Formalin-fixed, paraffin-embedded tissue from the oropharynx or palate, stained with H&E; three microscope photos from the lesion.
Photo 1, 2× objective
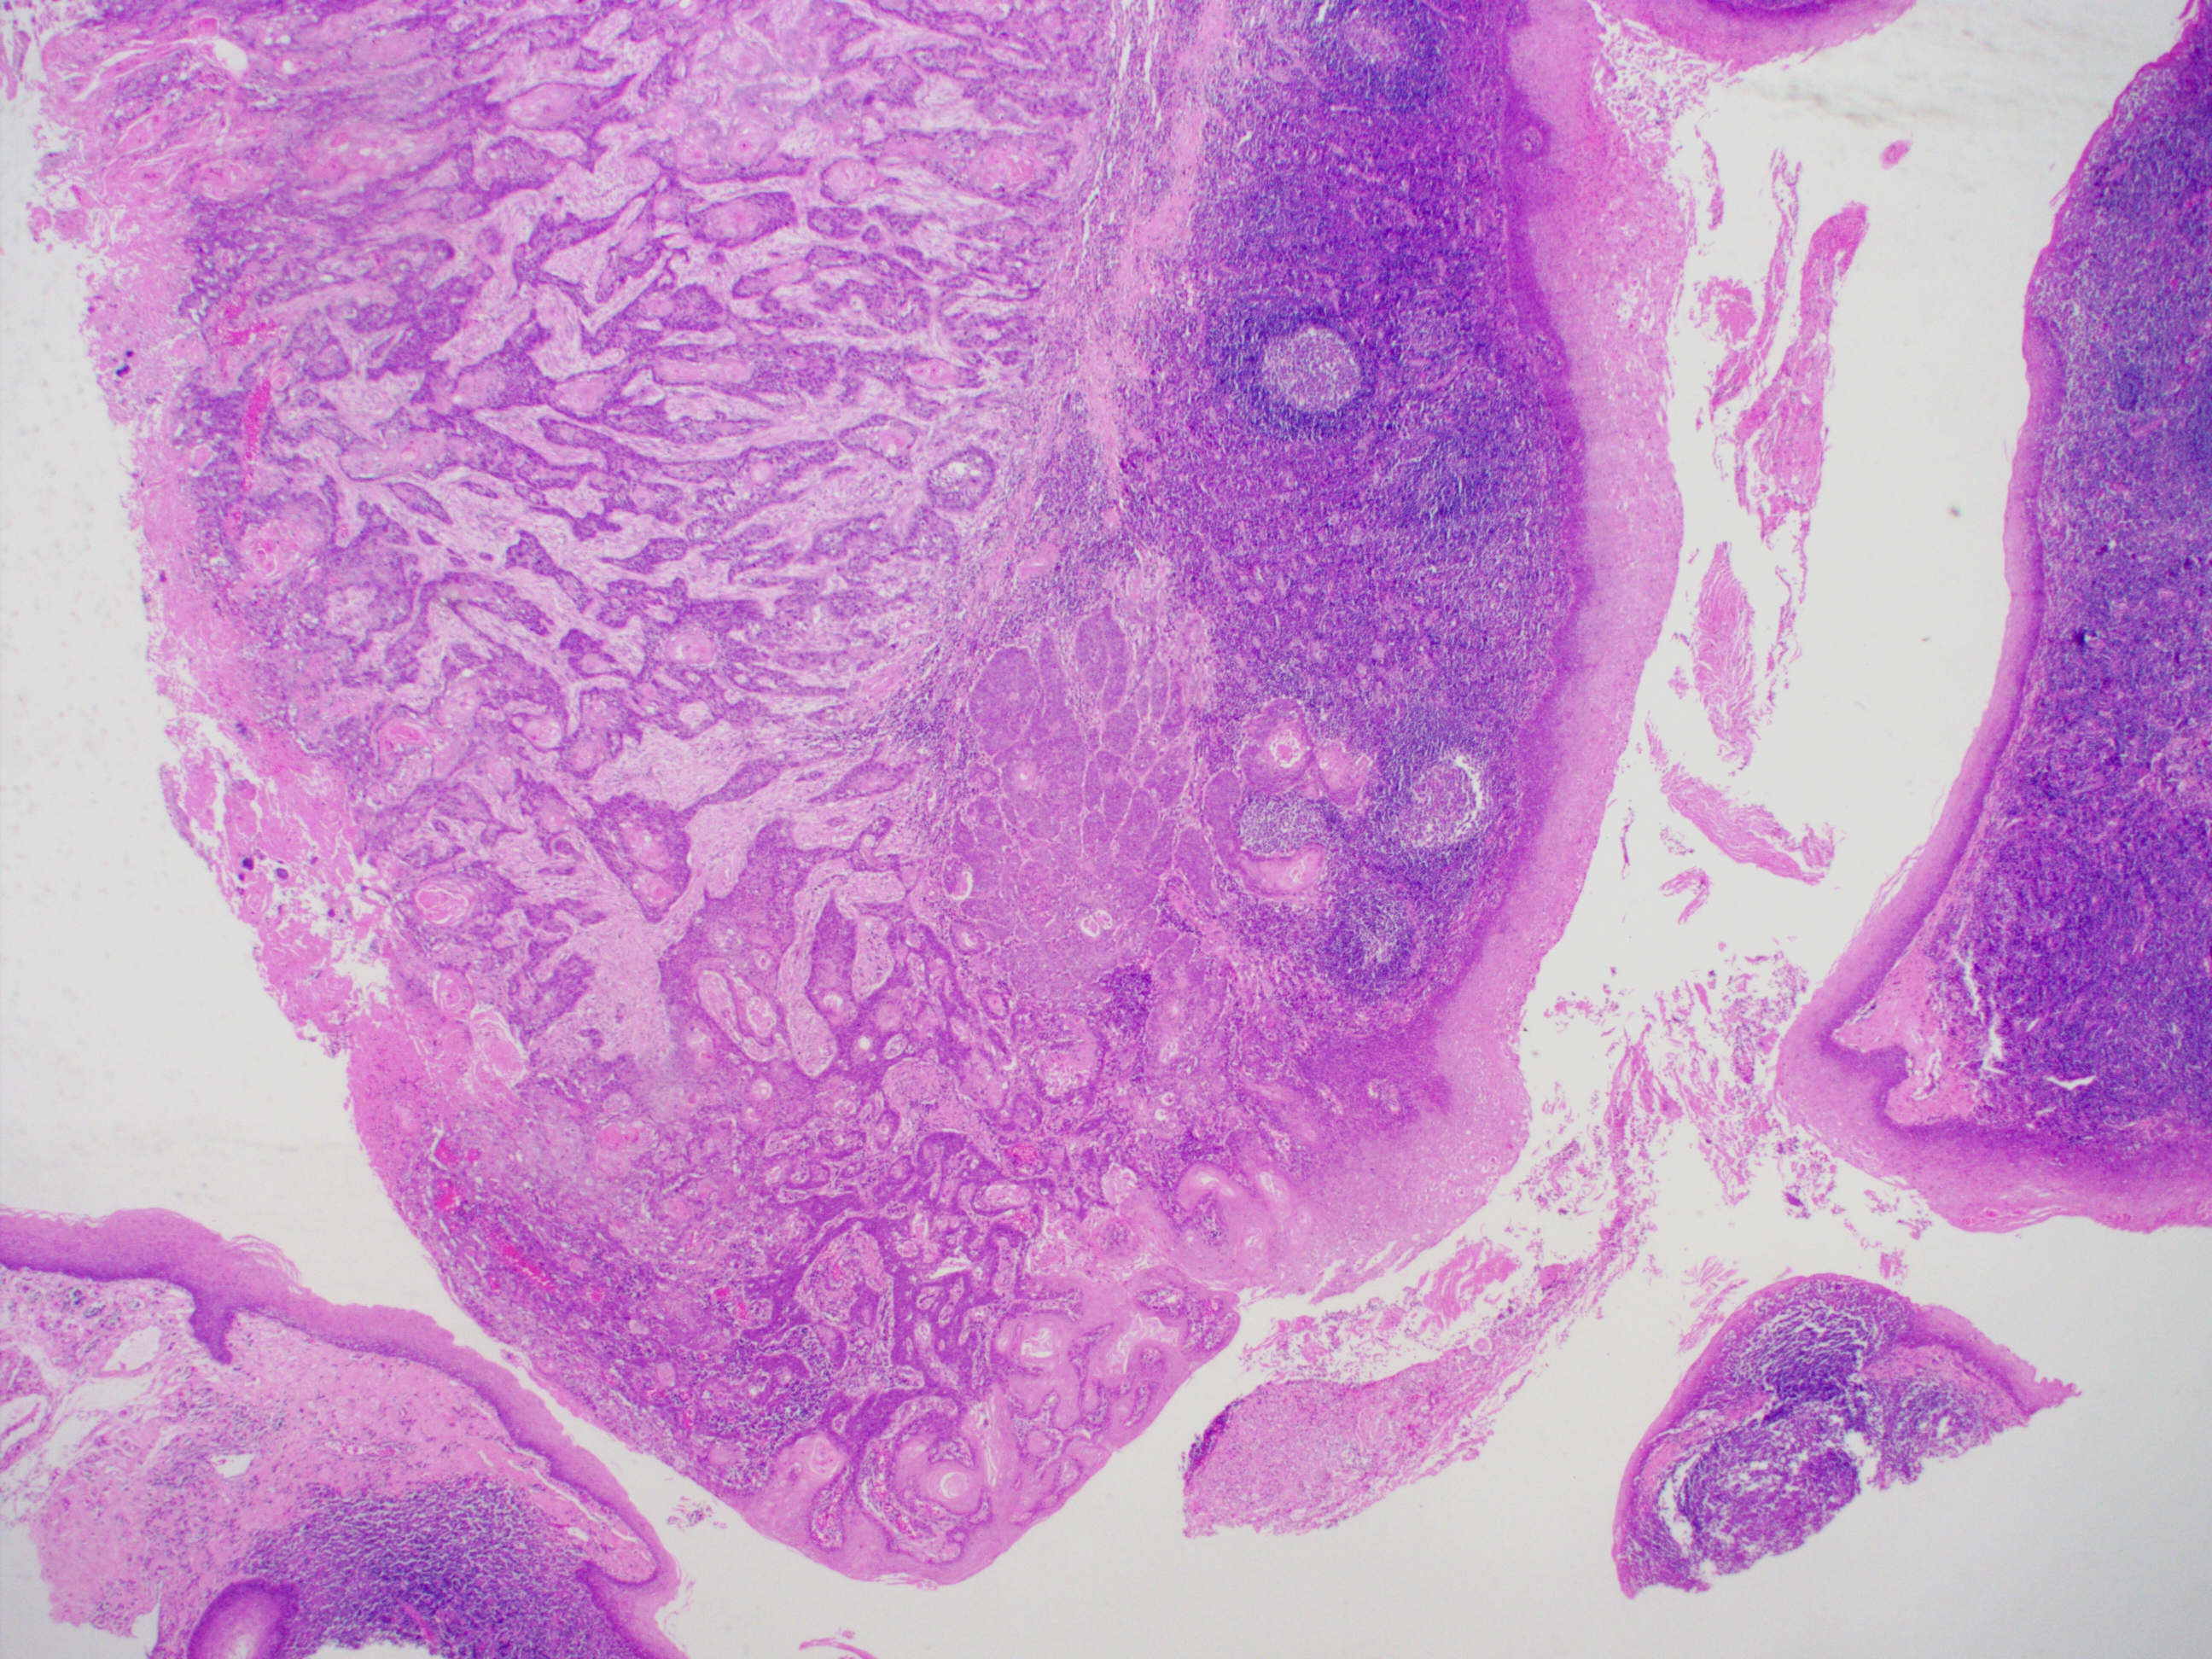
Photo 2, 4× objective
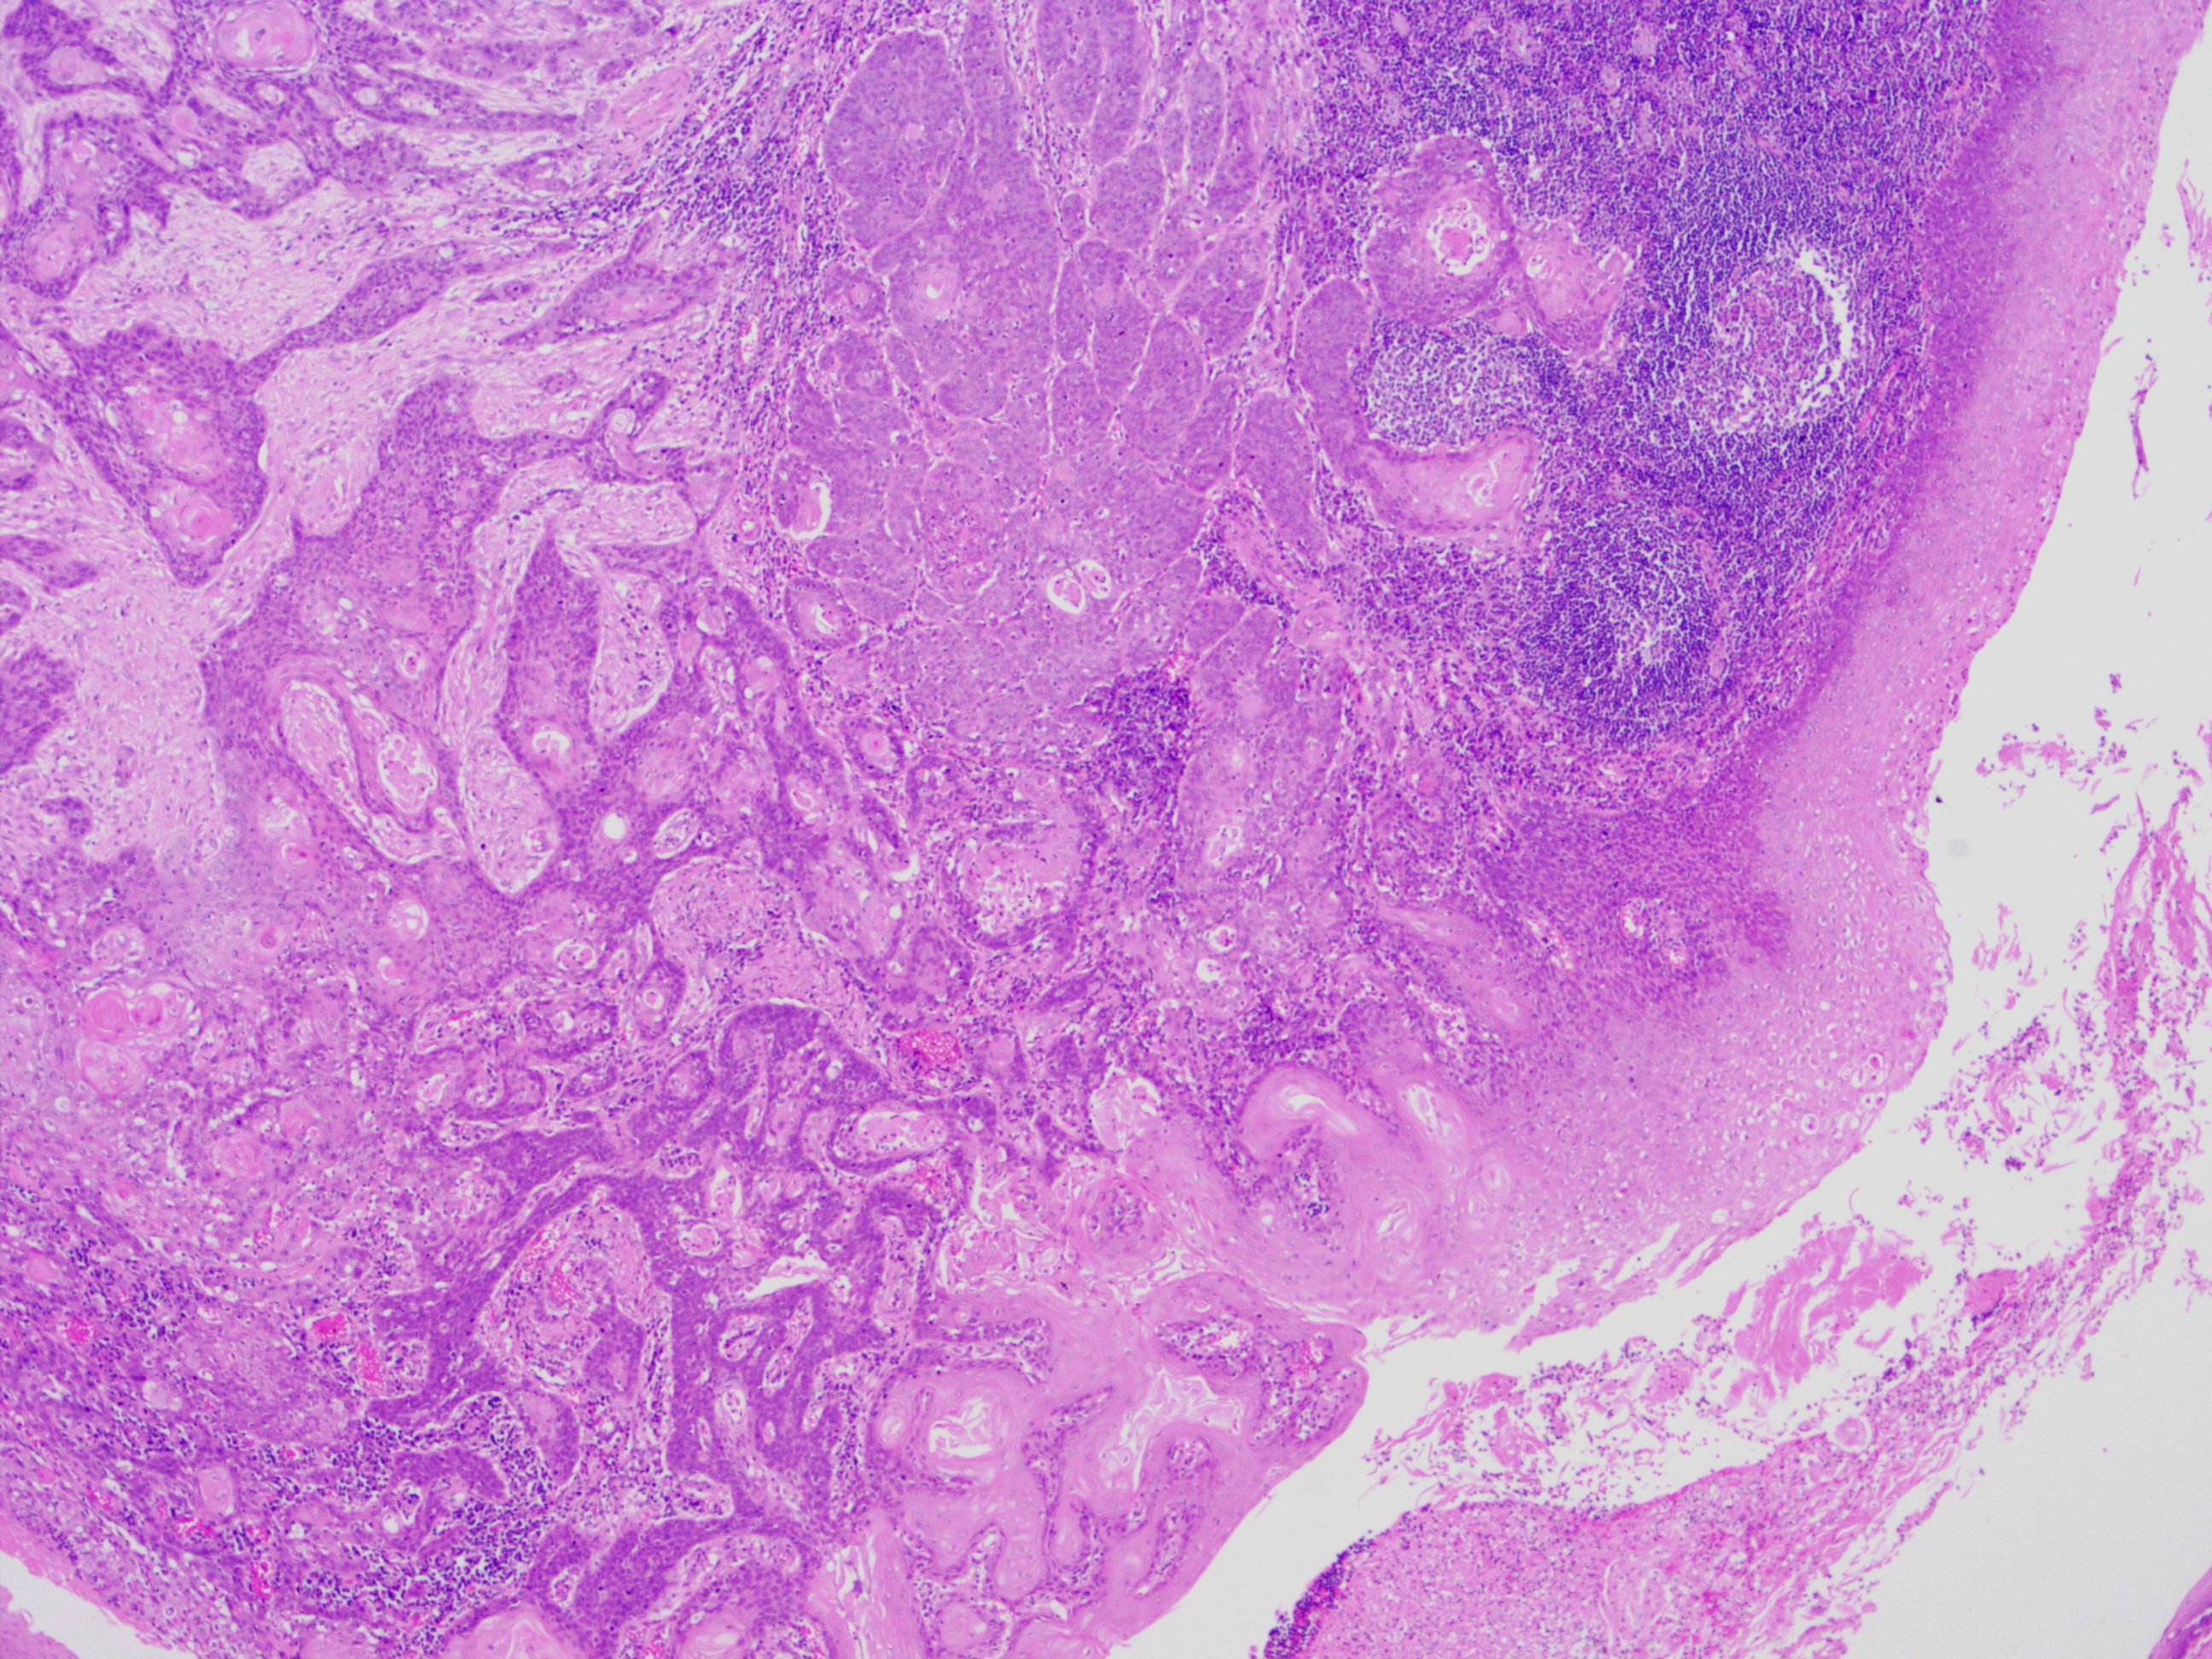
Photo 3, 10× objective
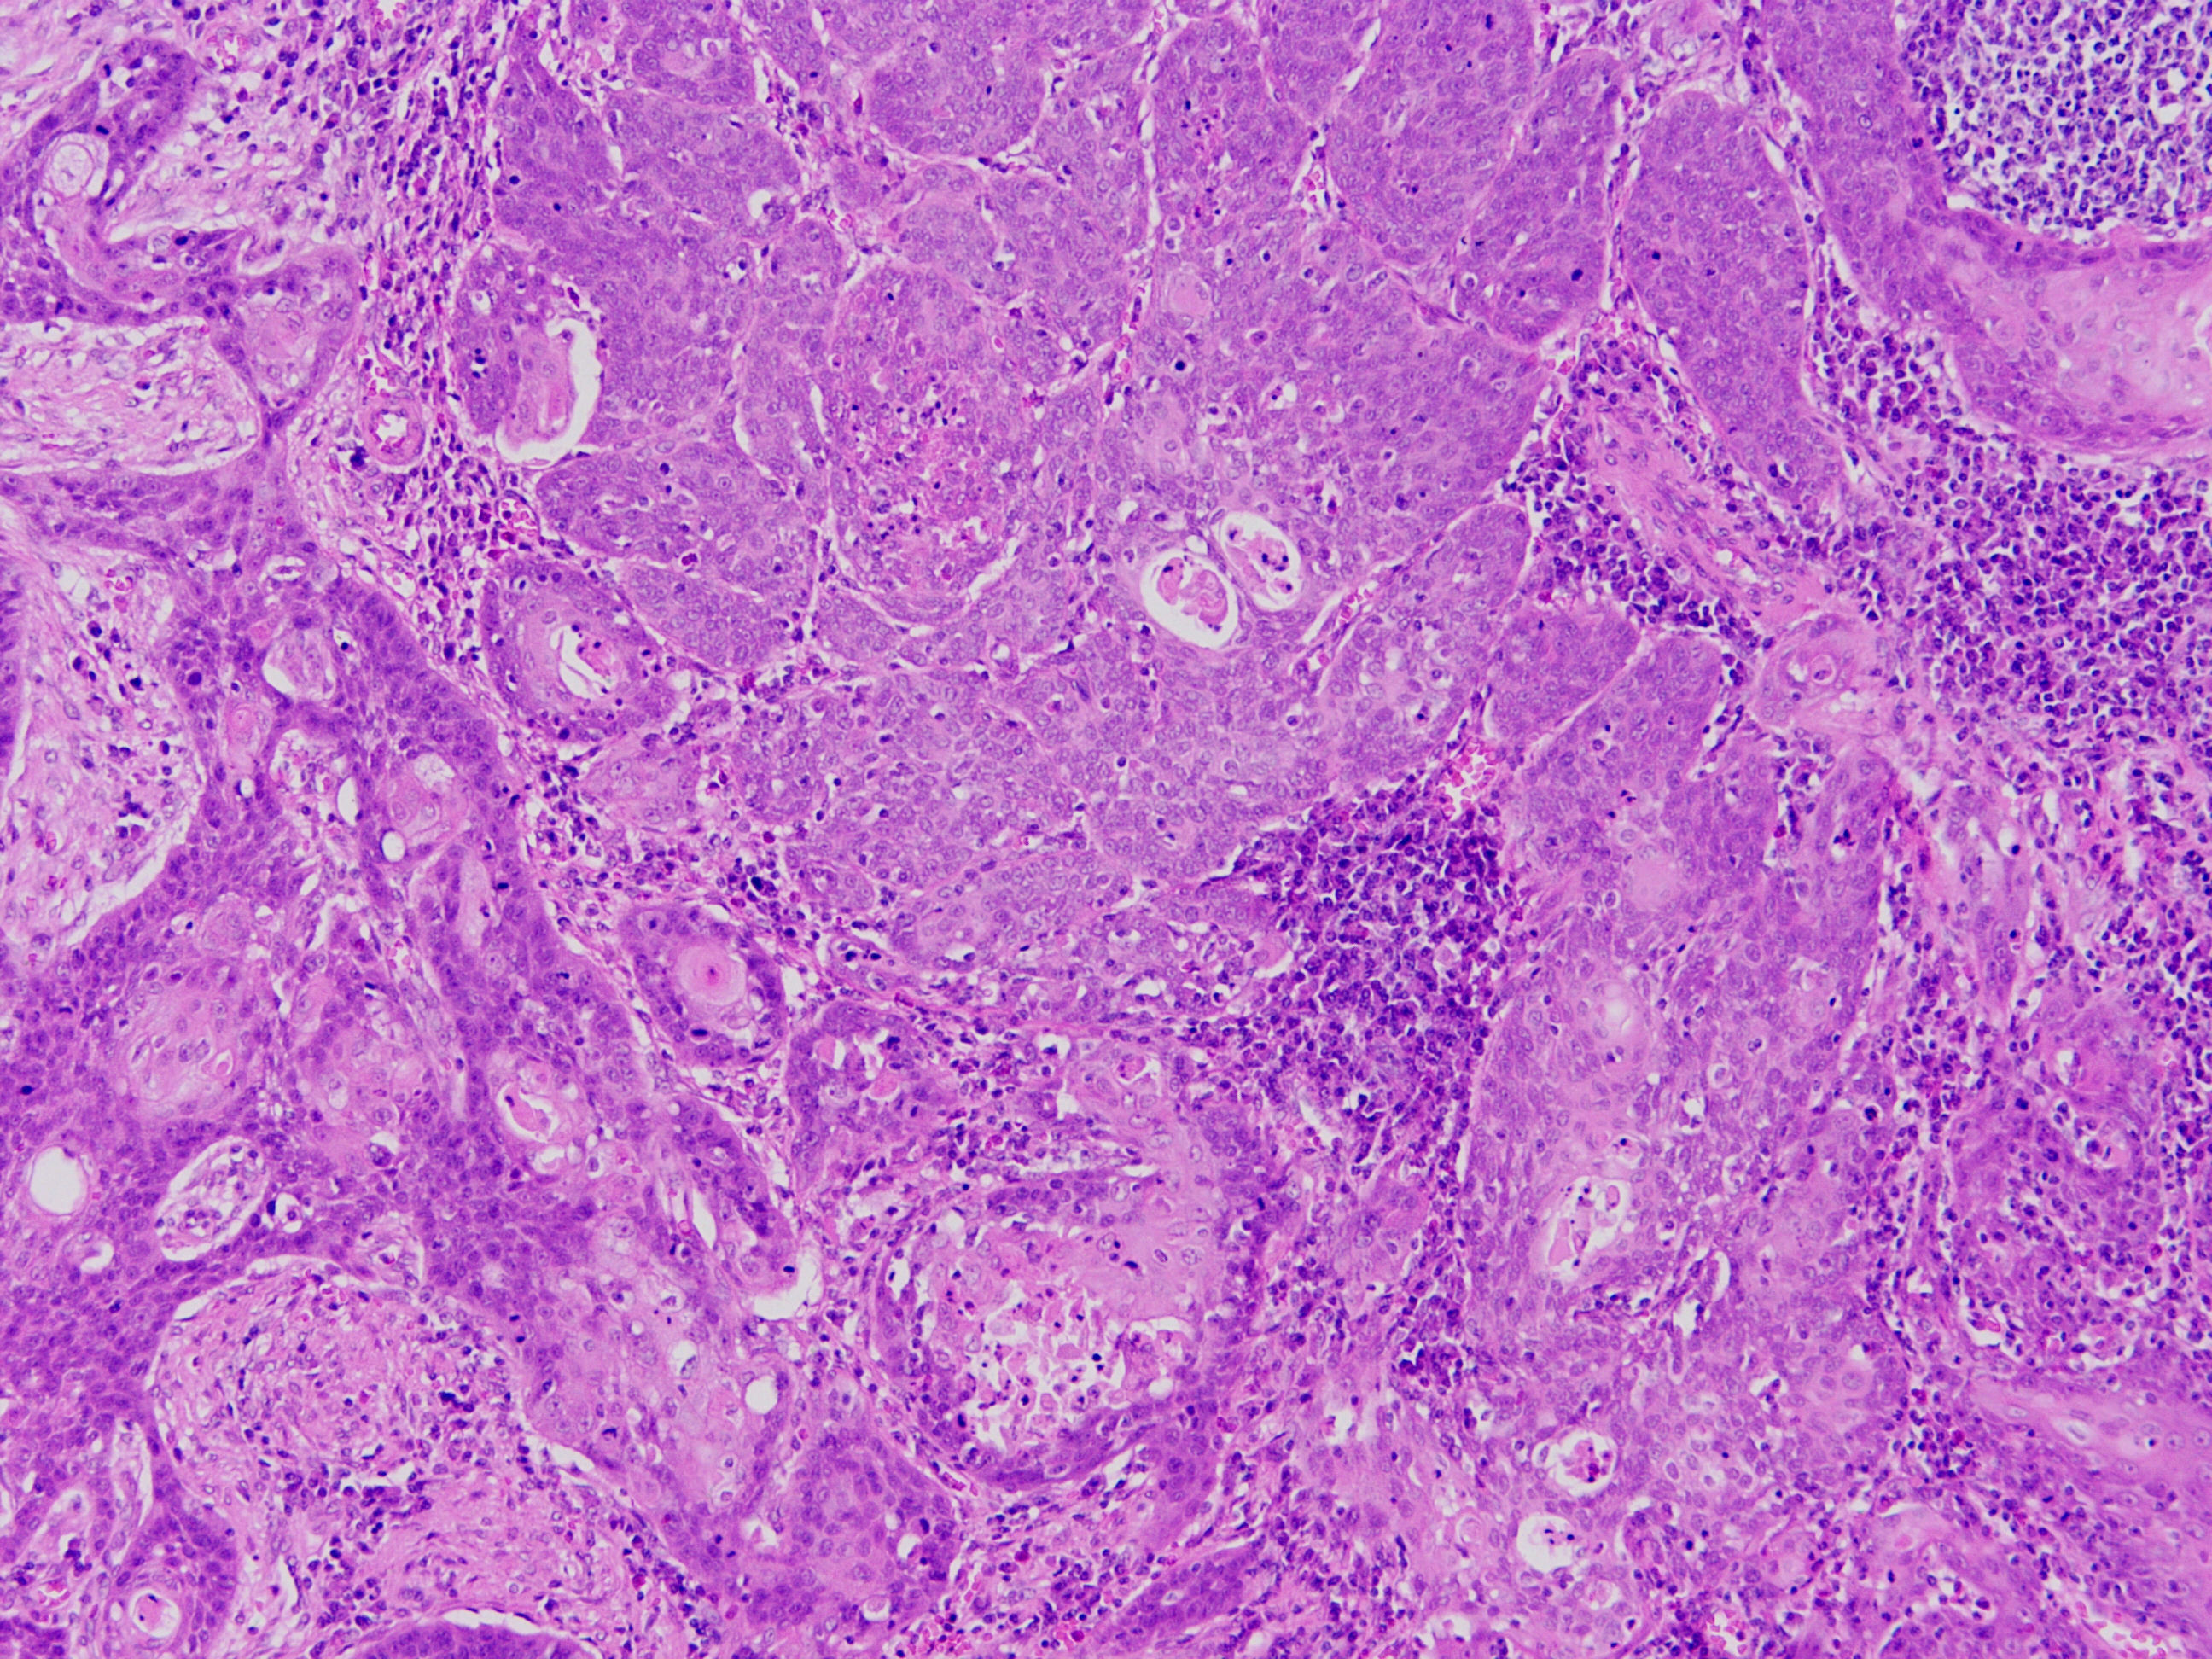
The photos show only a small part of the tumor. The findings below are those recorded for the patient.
Pathology gave a diagnosis of well differentiated squamous cell carcinoma of the oropharynx or palate. No evidence of vascular invasion, perineural invasion (PNI) or lymph node metastasis is recorded. The record gives the resection margin as negative.